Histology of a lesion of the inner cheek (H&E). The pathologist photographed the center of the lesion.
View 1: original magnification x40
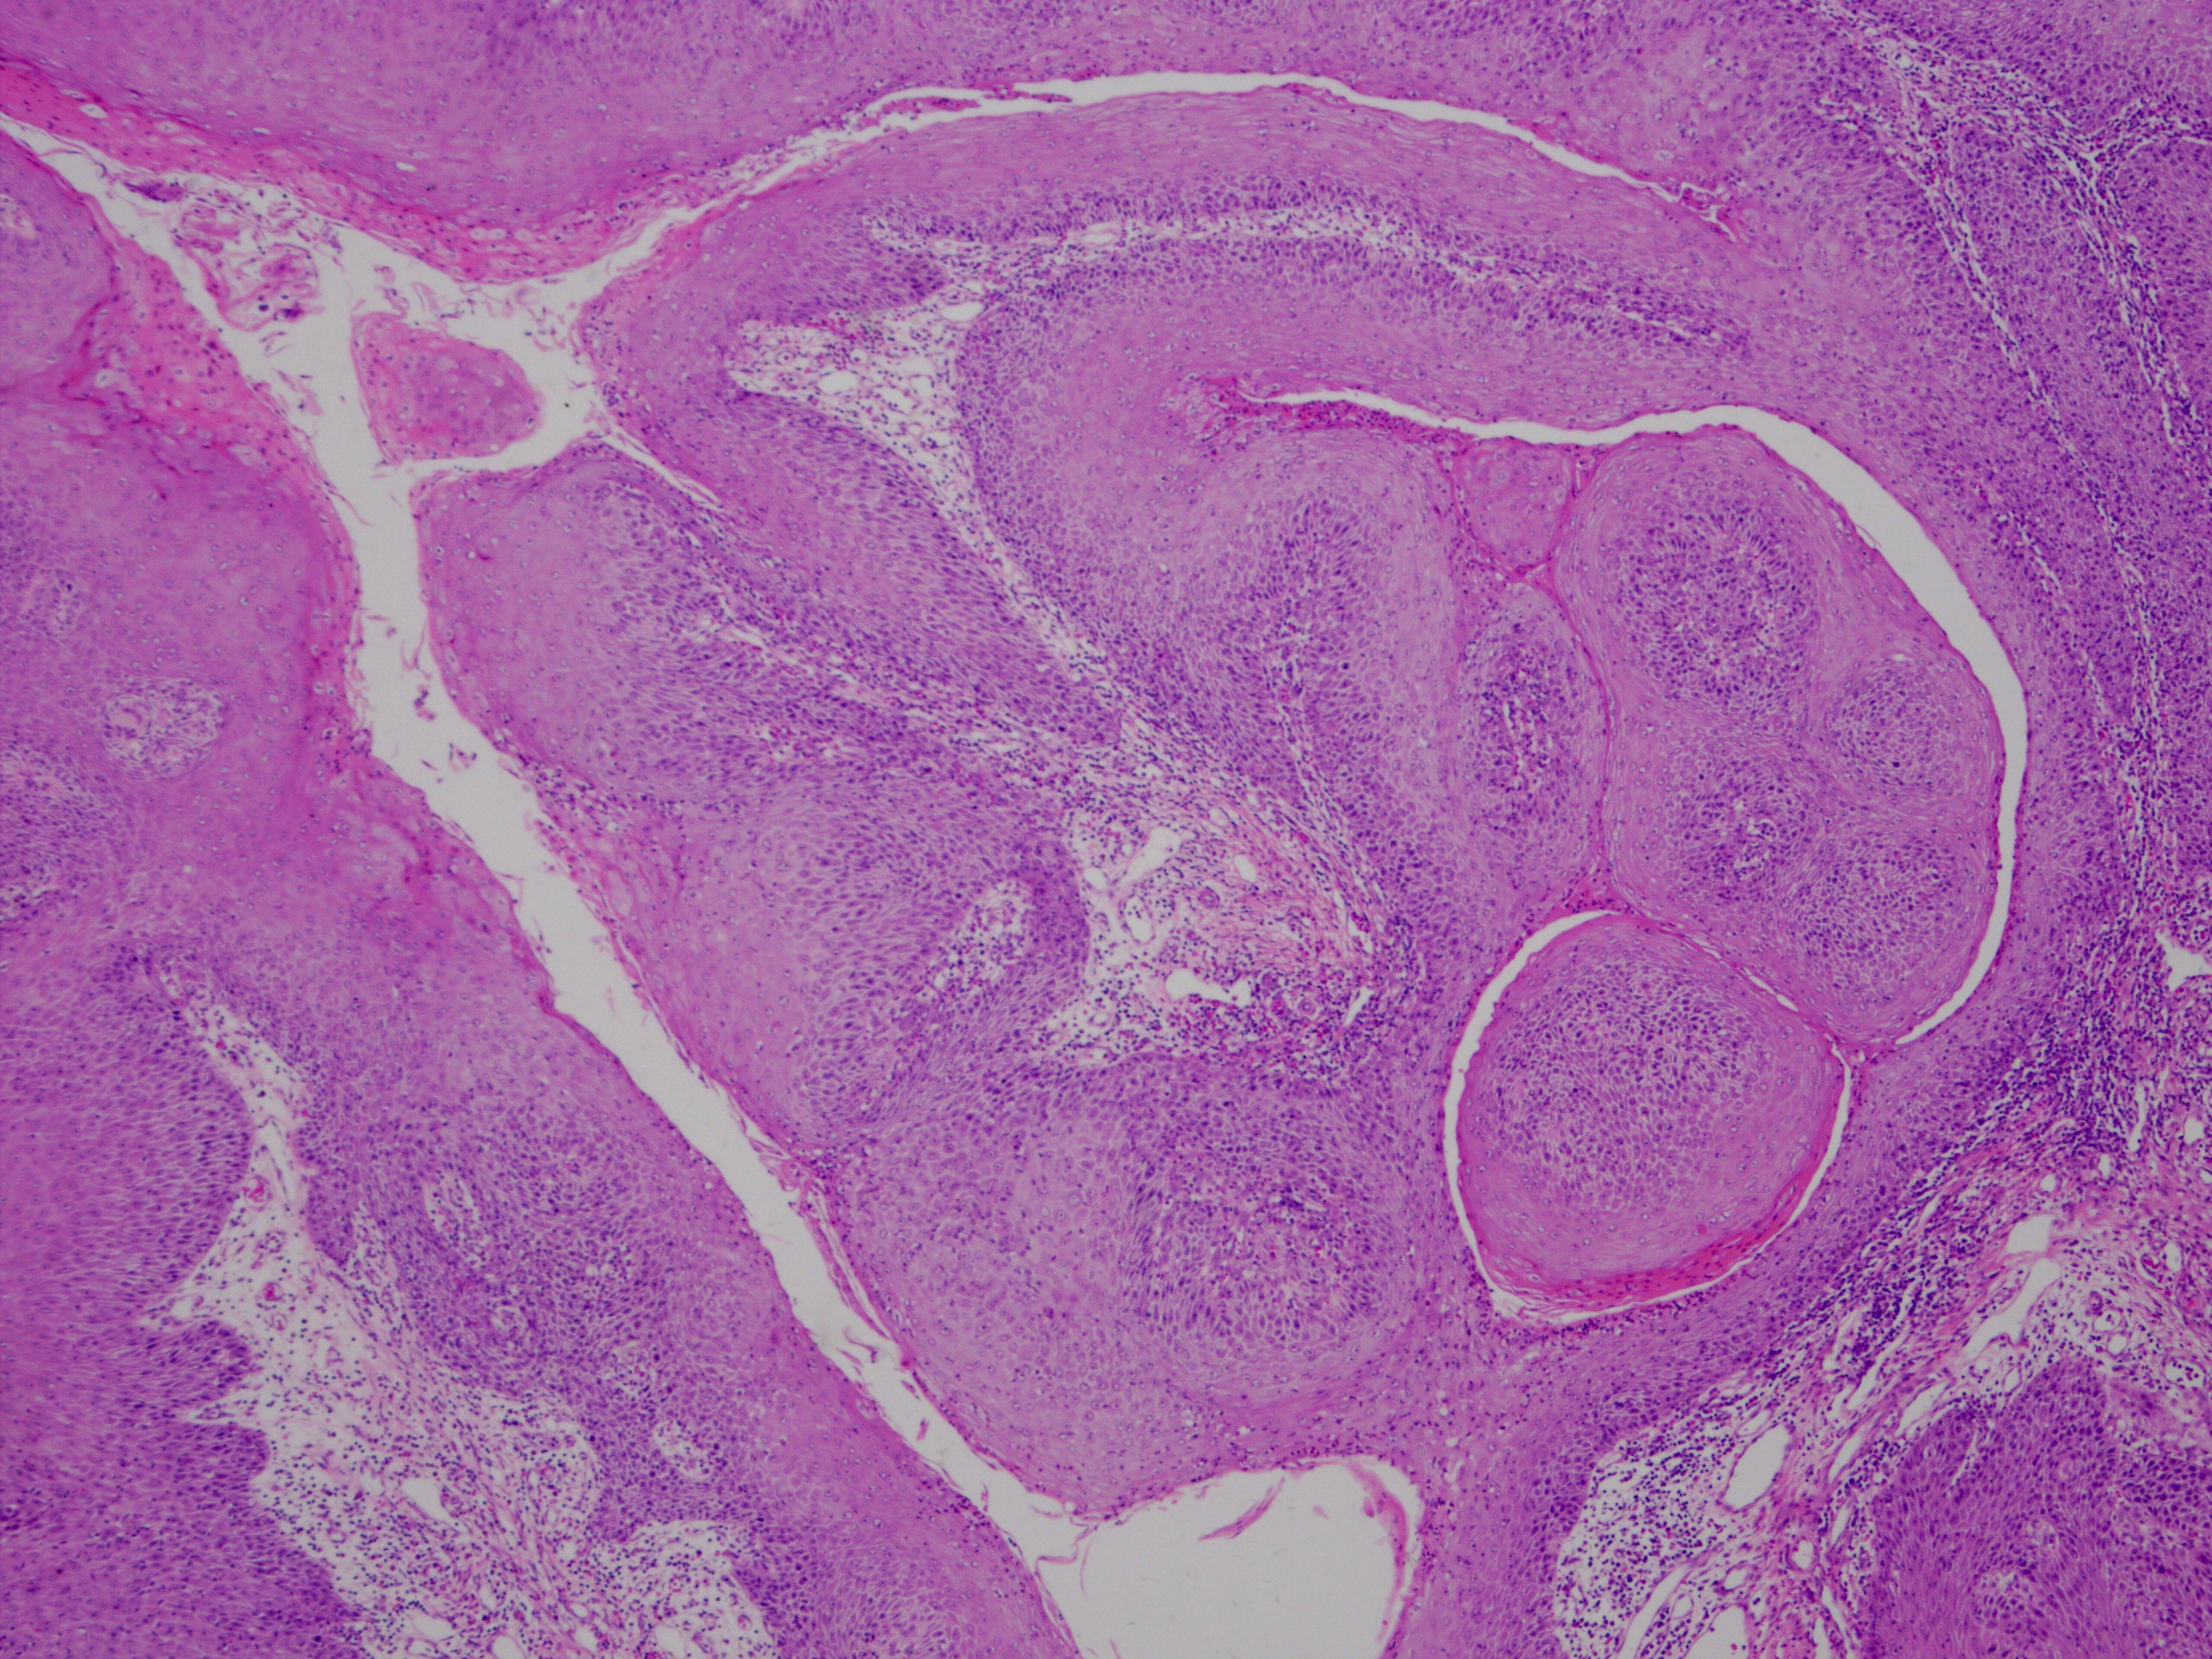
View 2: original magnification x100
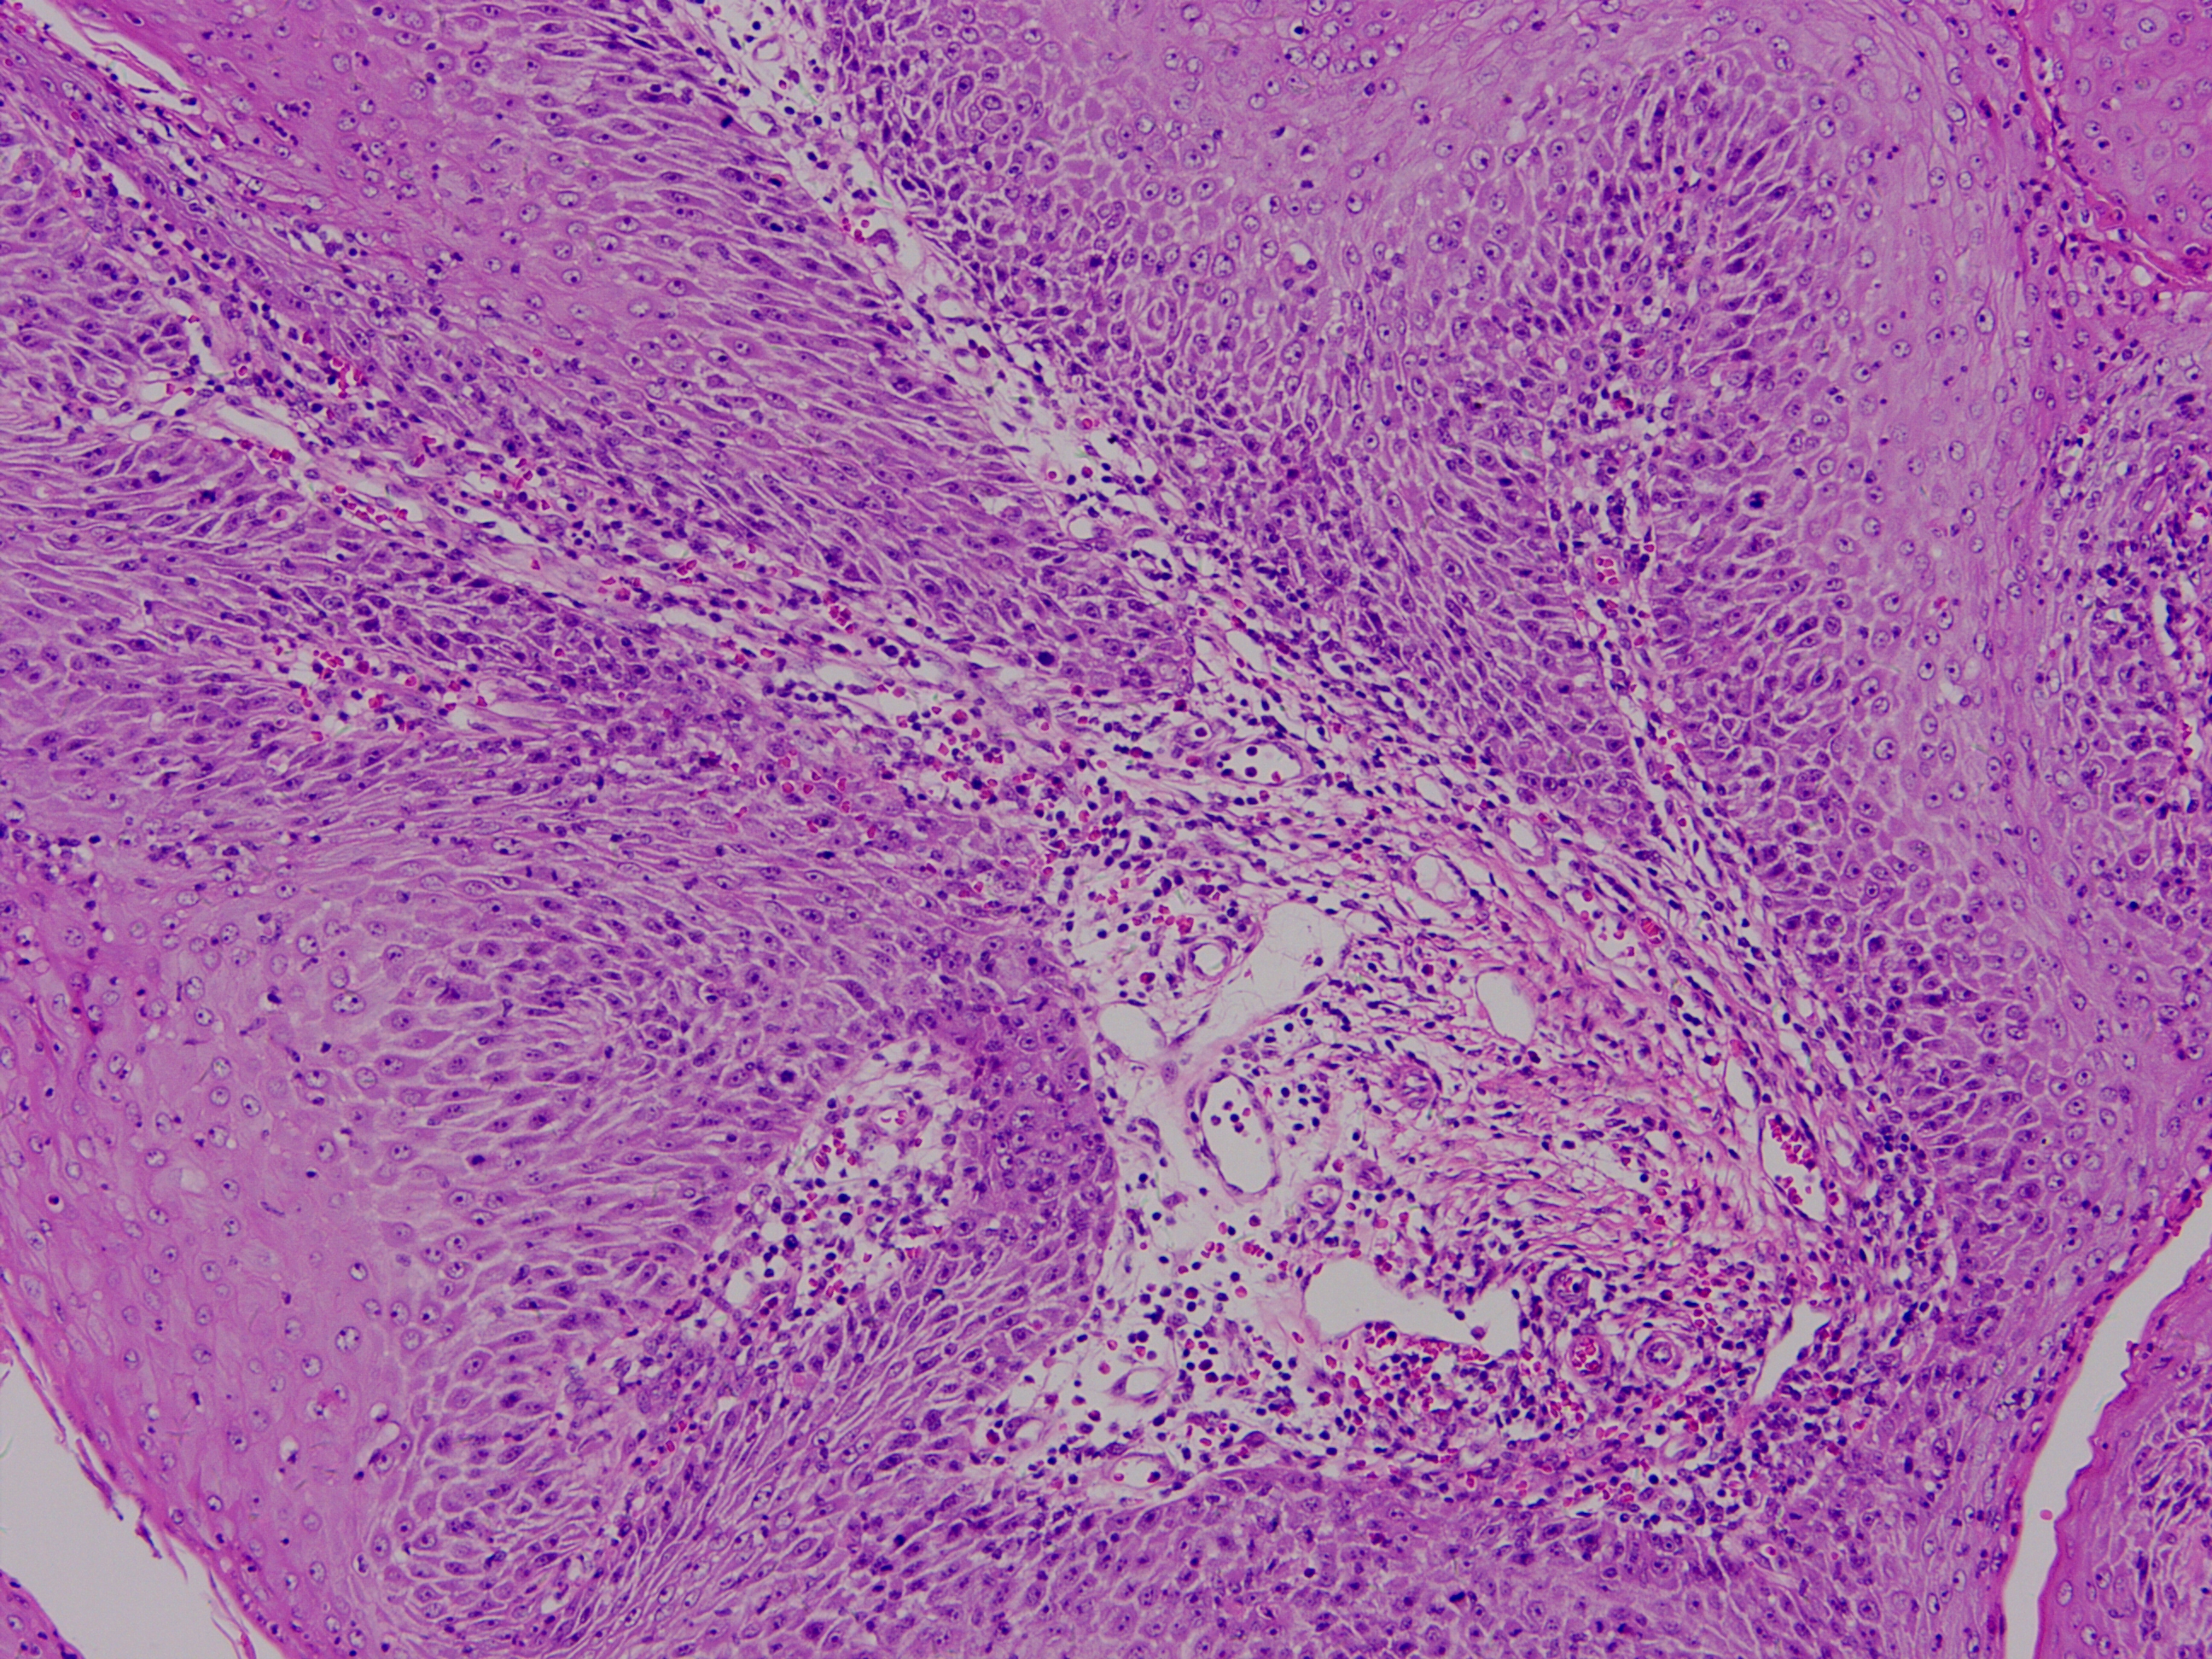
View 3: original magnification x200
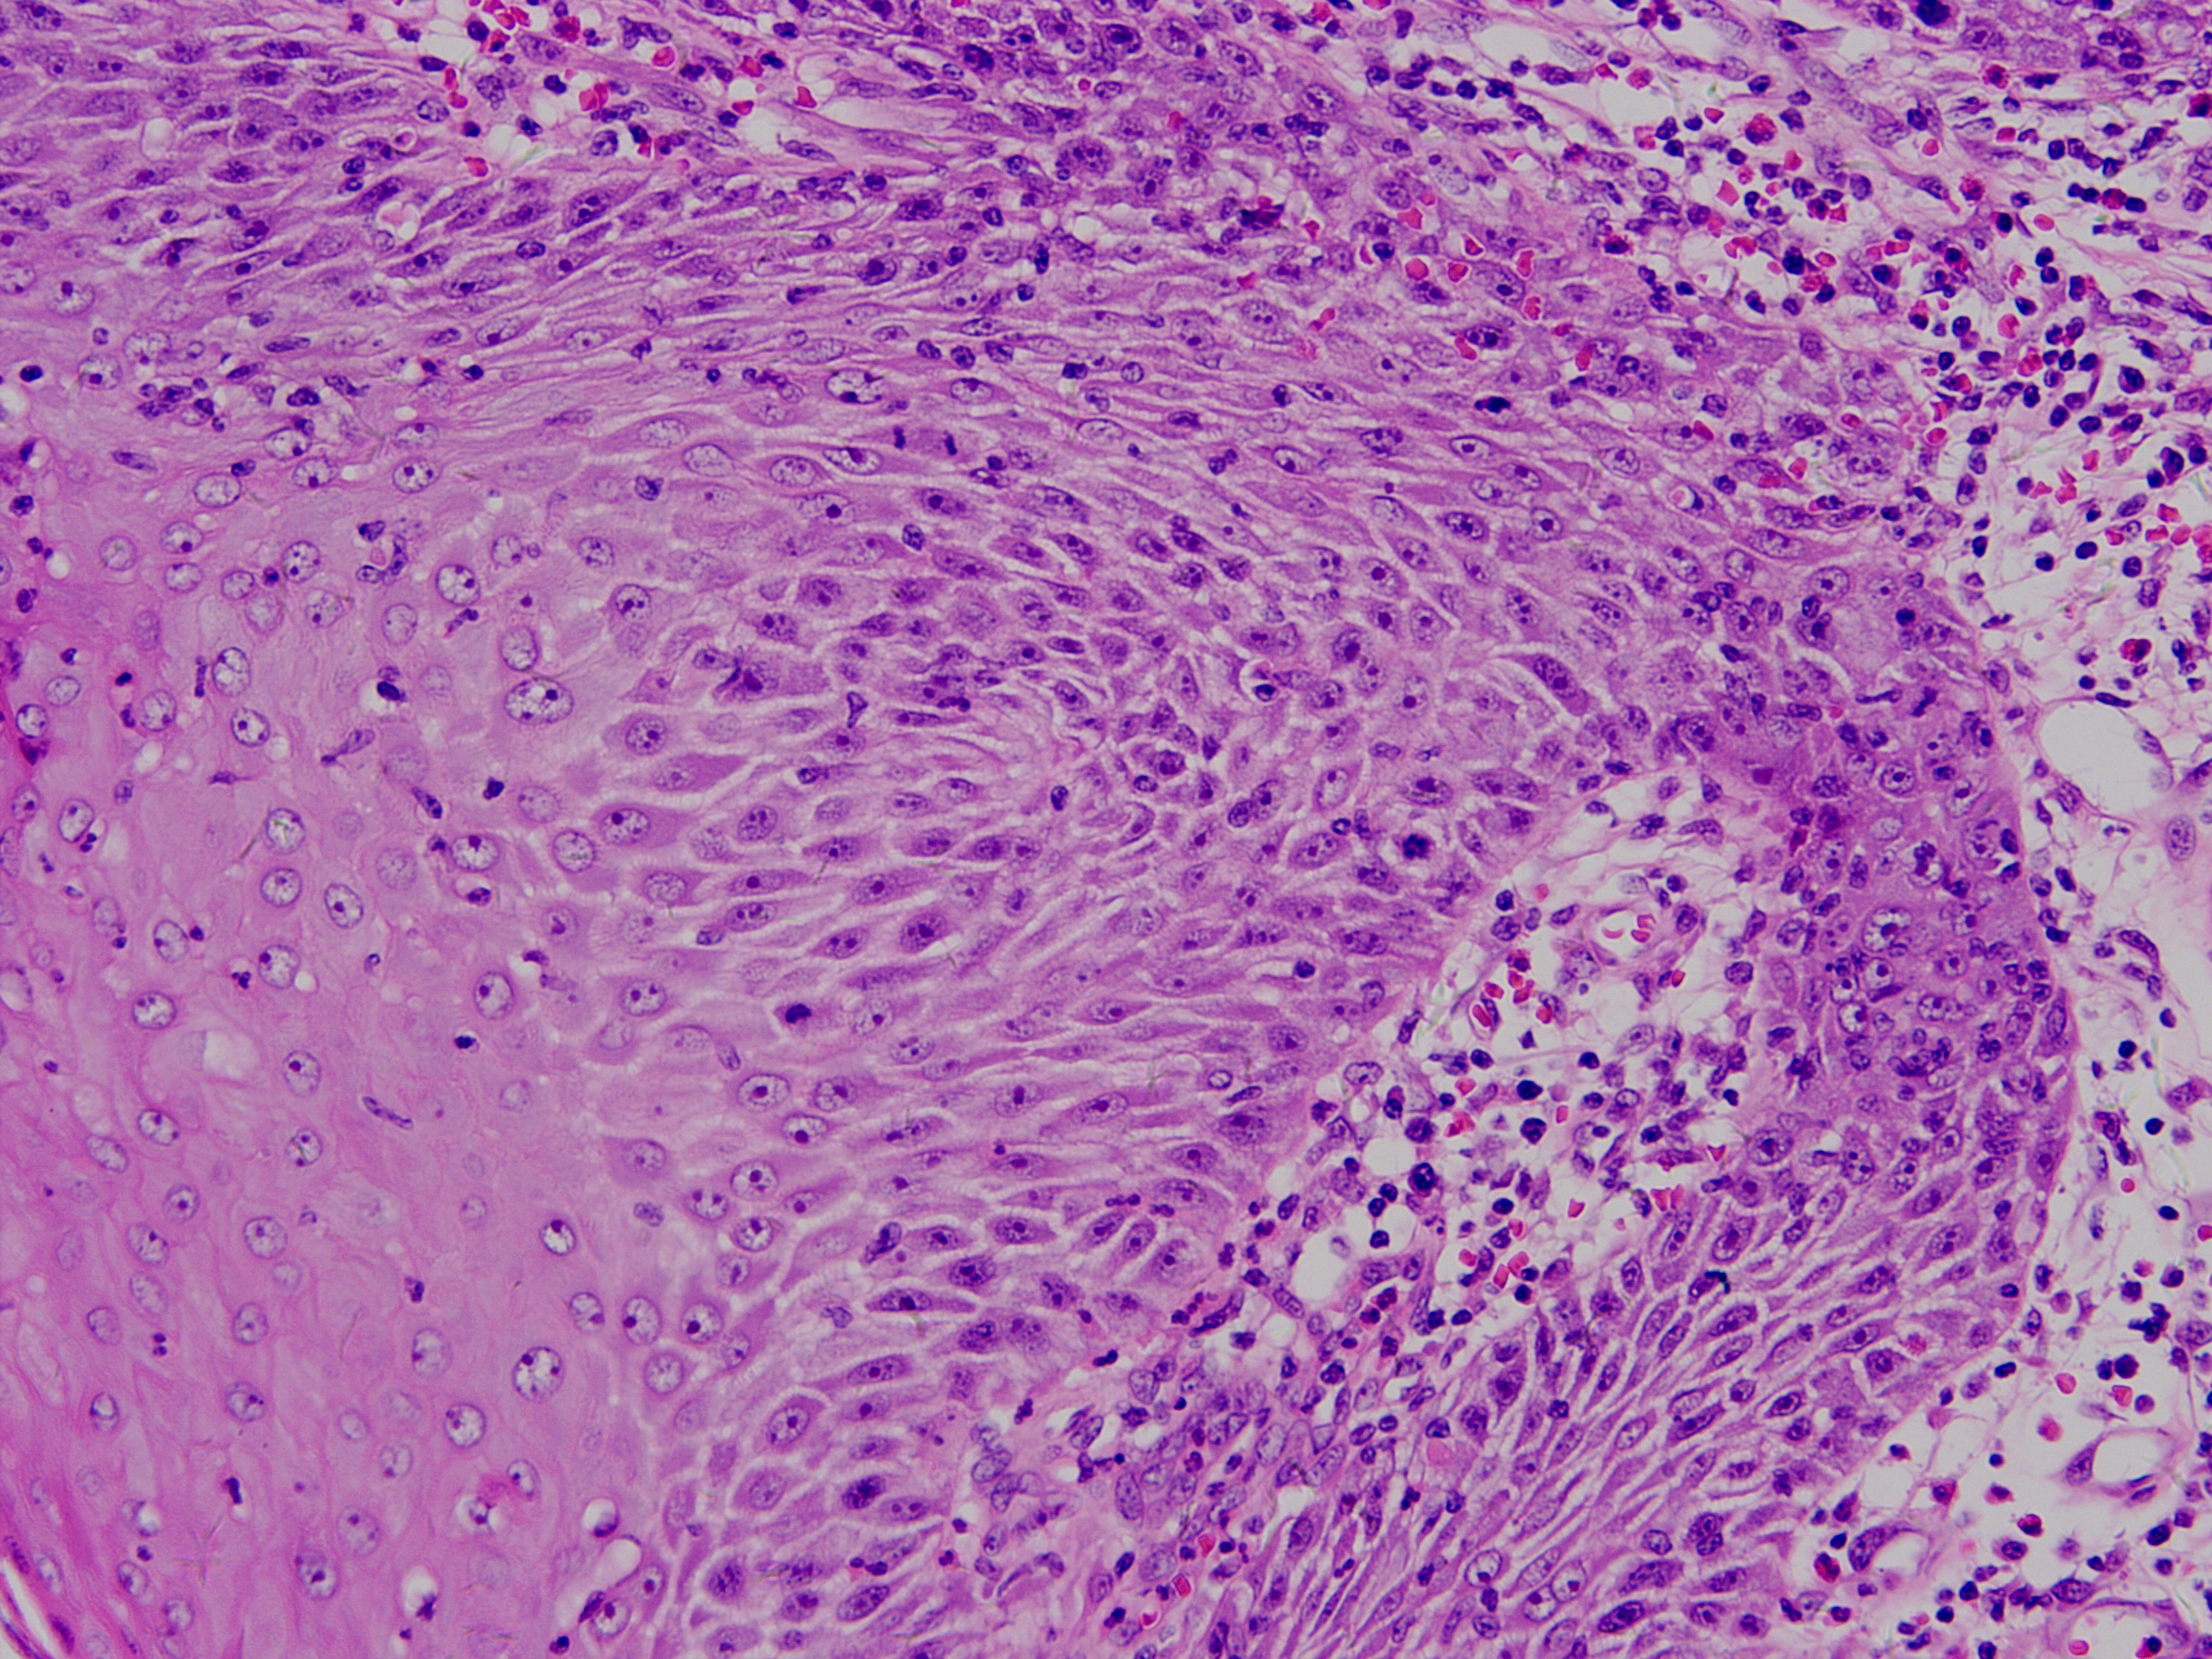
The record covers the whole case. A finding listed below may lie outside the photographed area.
Diagnosis: oral squamous cell carcinoma
Histologic grade: well differentiated
Perineural invasion (PNI): not recorded
Vascular invasion: not recorded
Lymph node metastasis: not recorded
Resection margin: clear of tumor